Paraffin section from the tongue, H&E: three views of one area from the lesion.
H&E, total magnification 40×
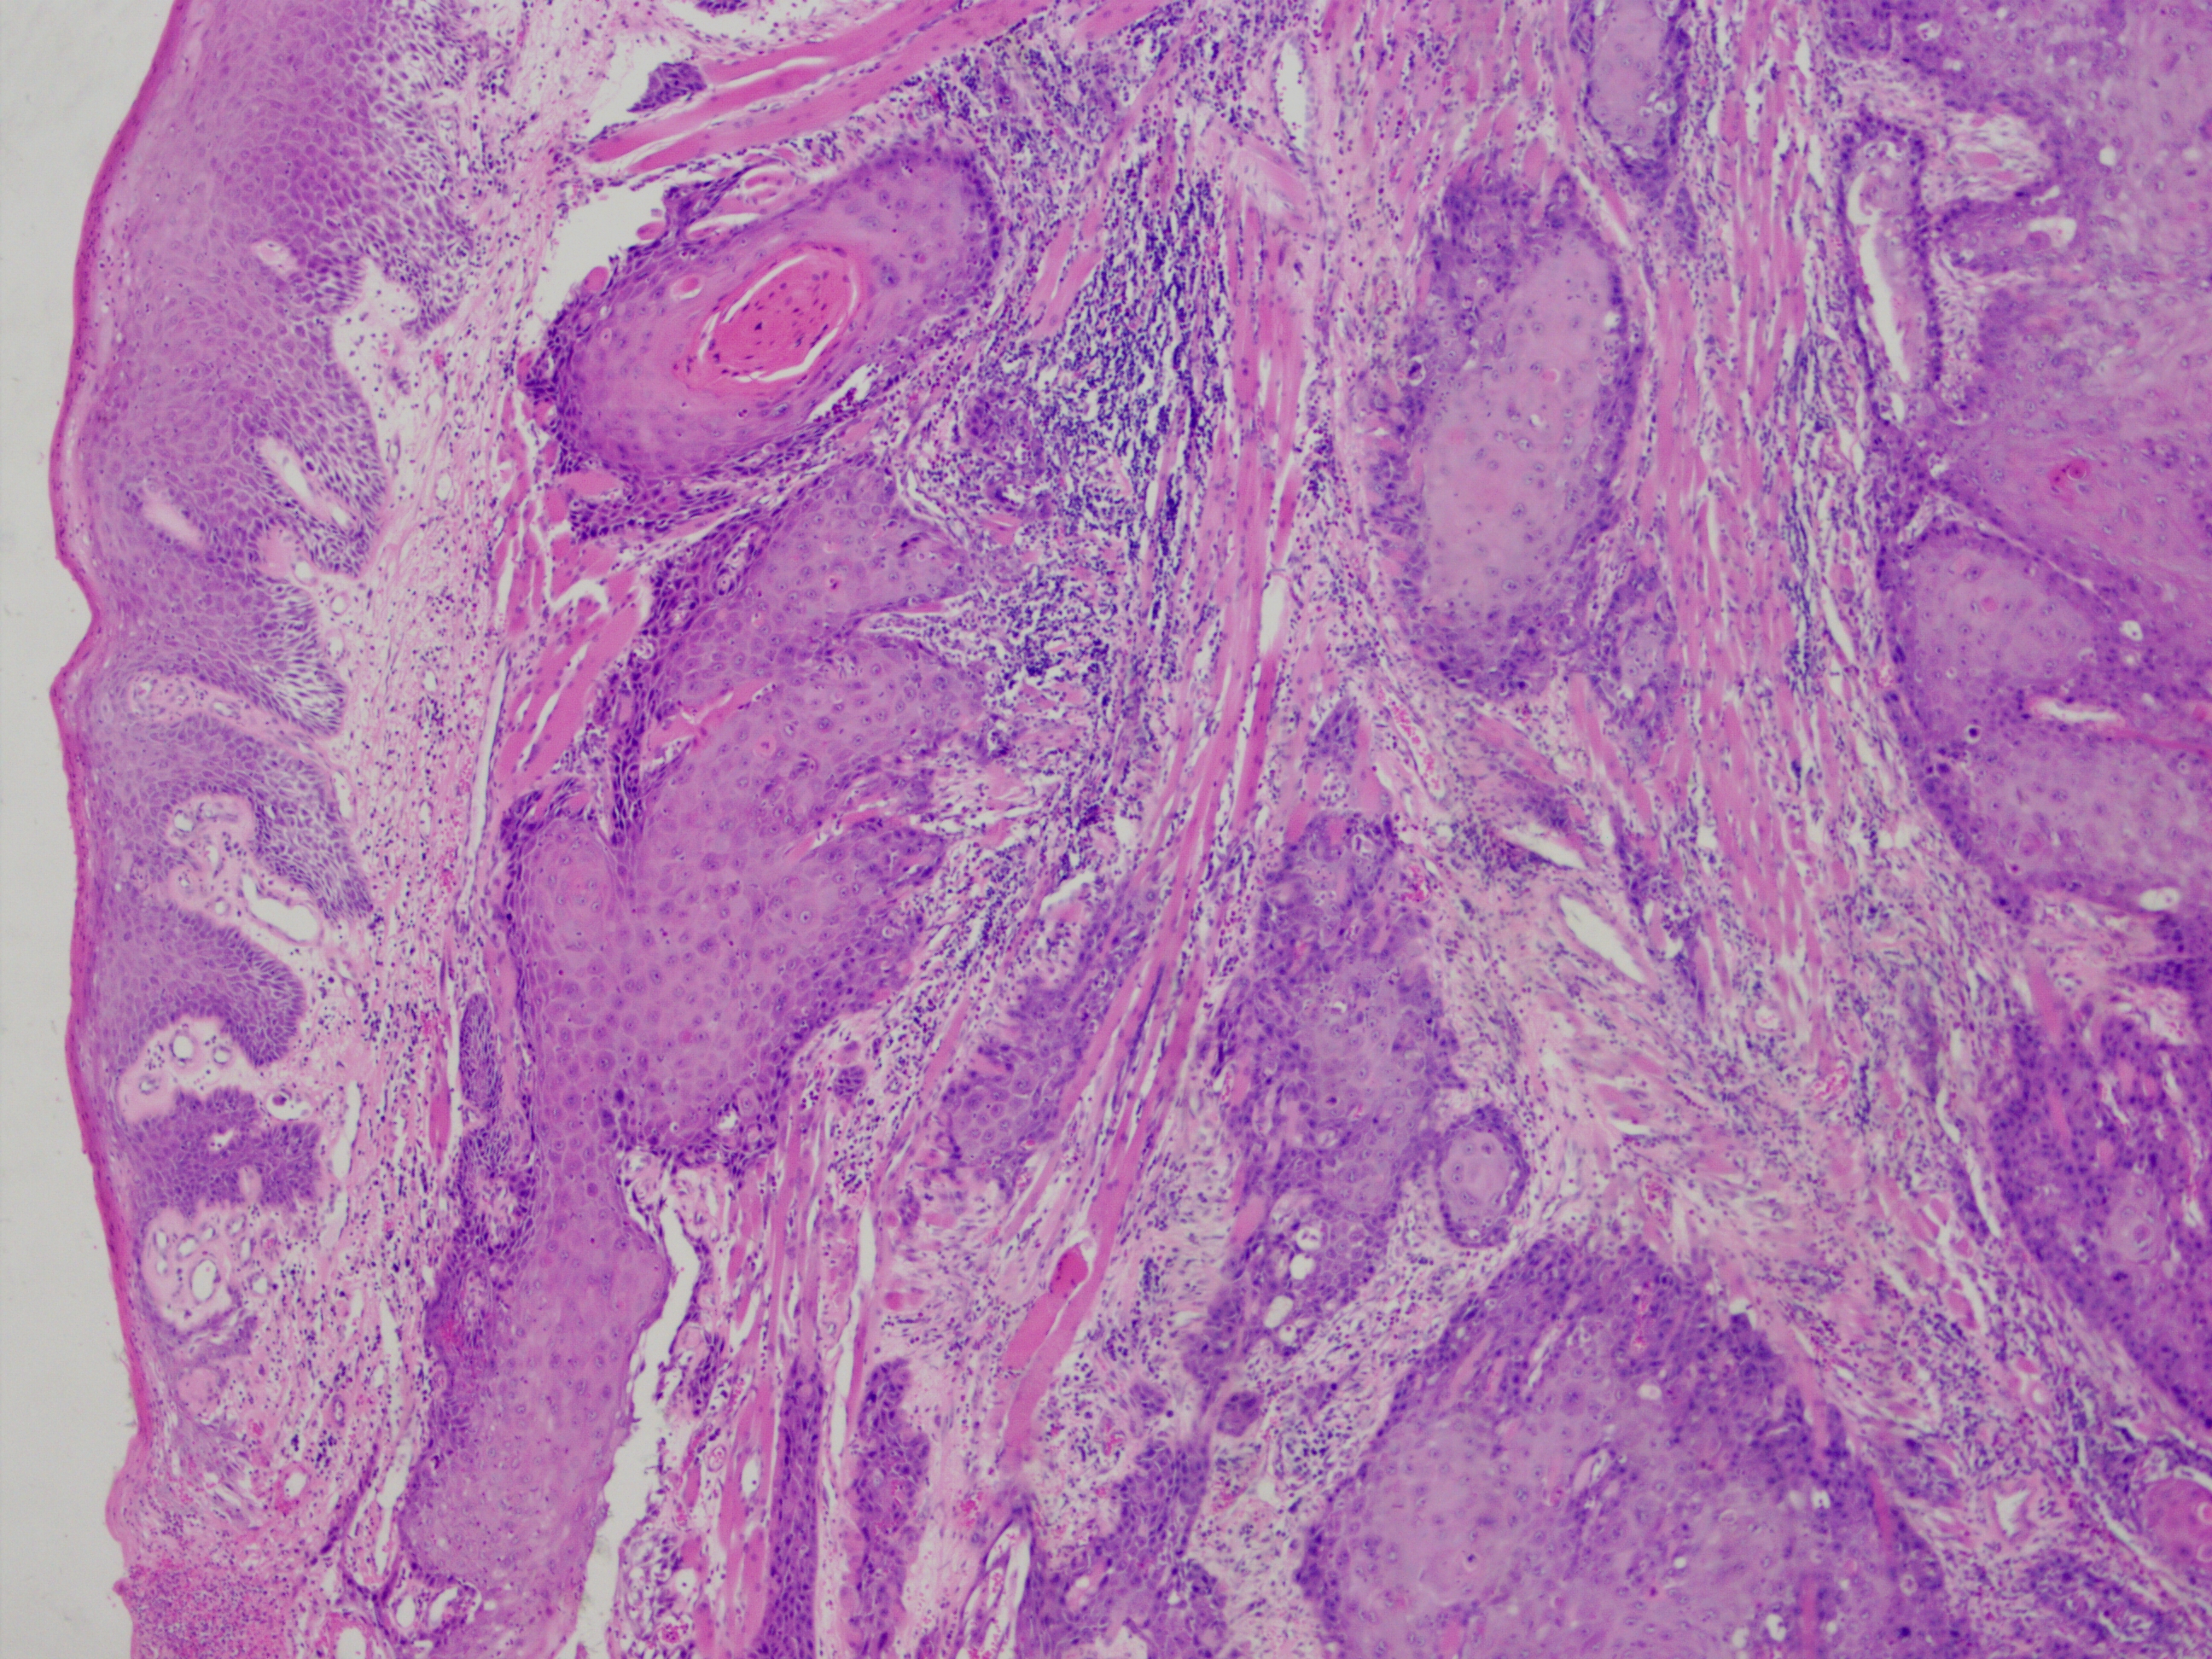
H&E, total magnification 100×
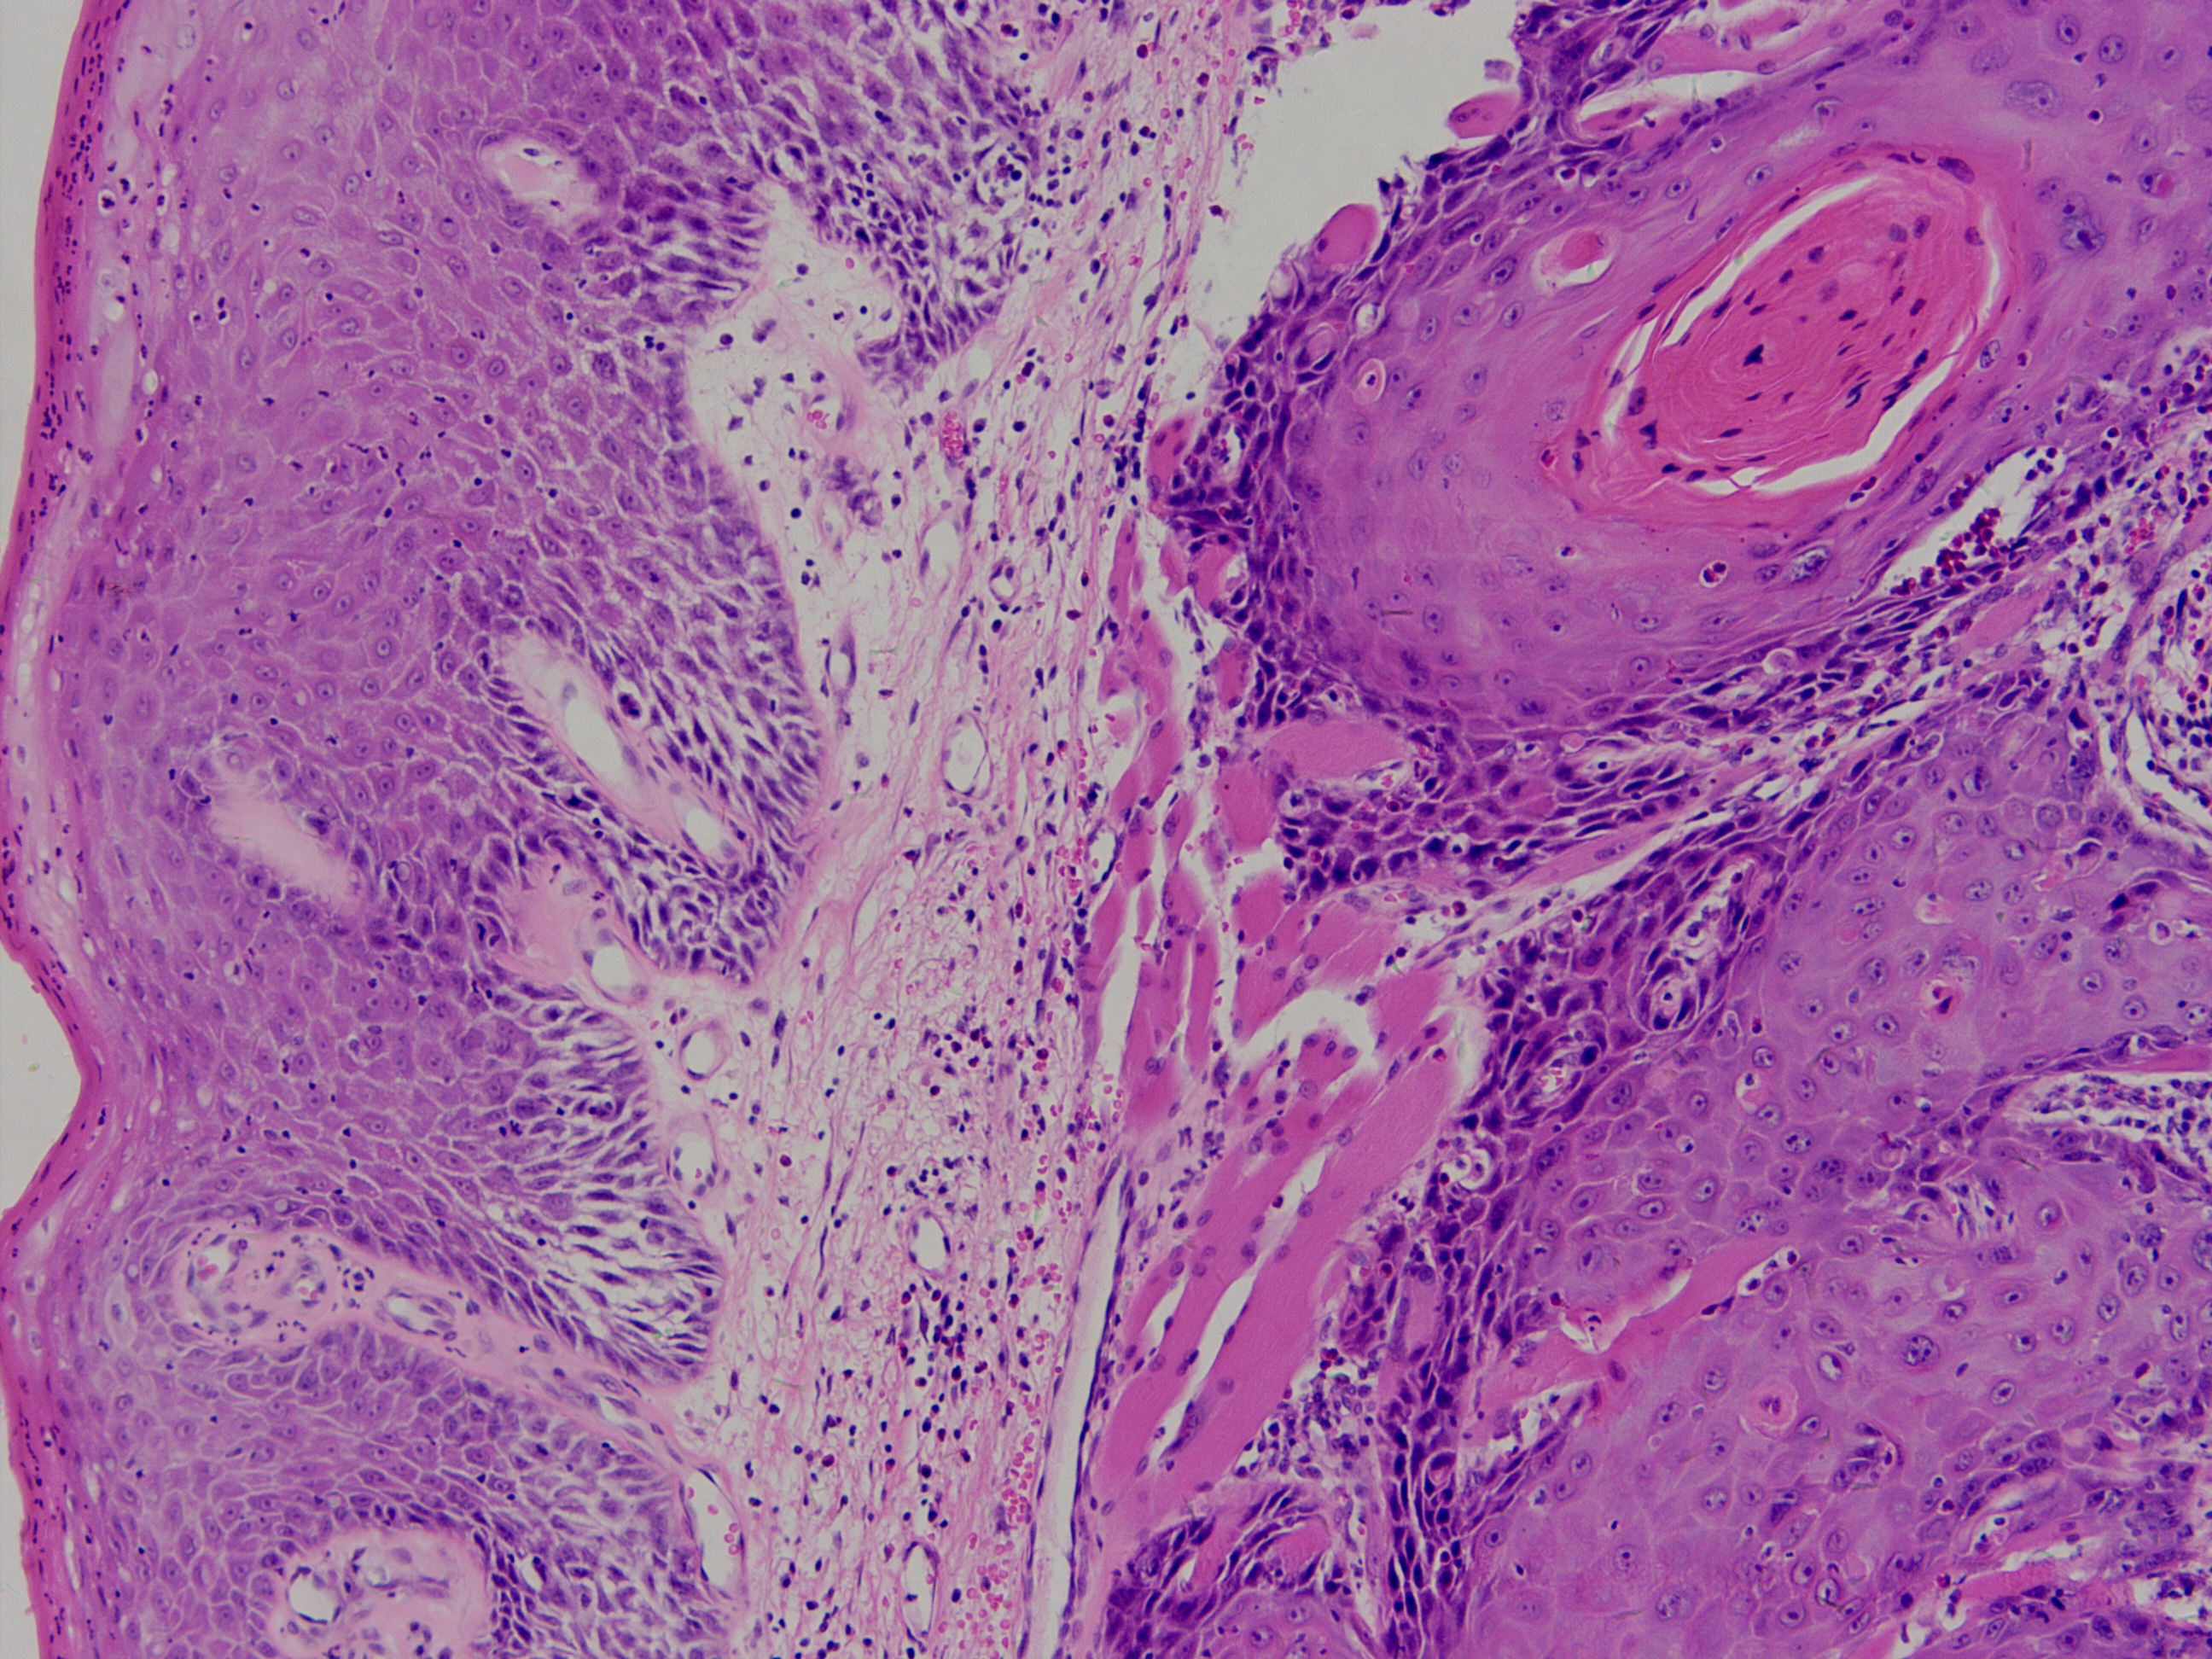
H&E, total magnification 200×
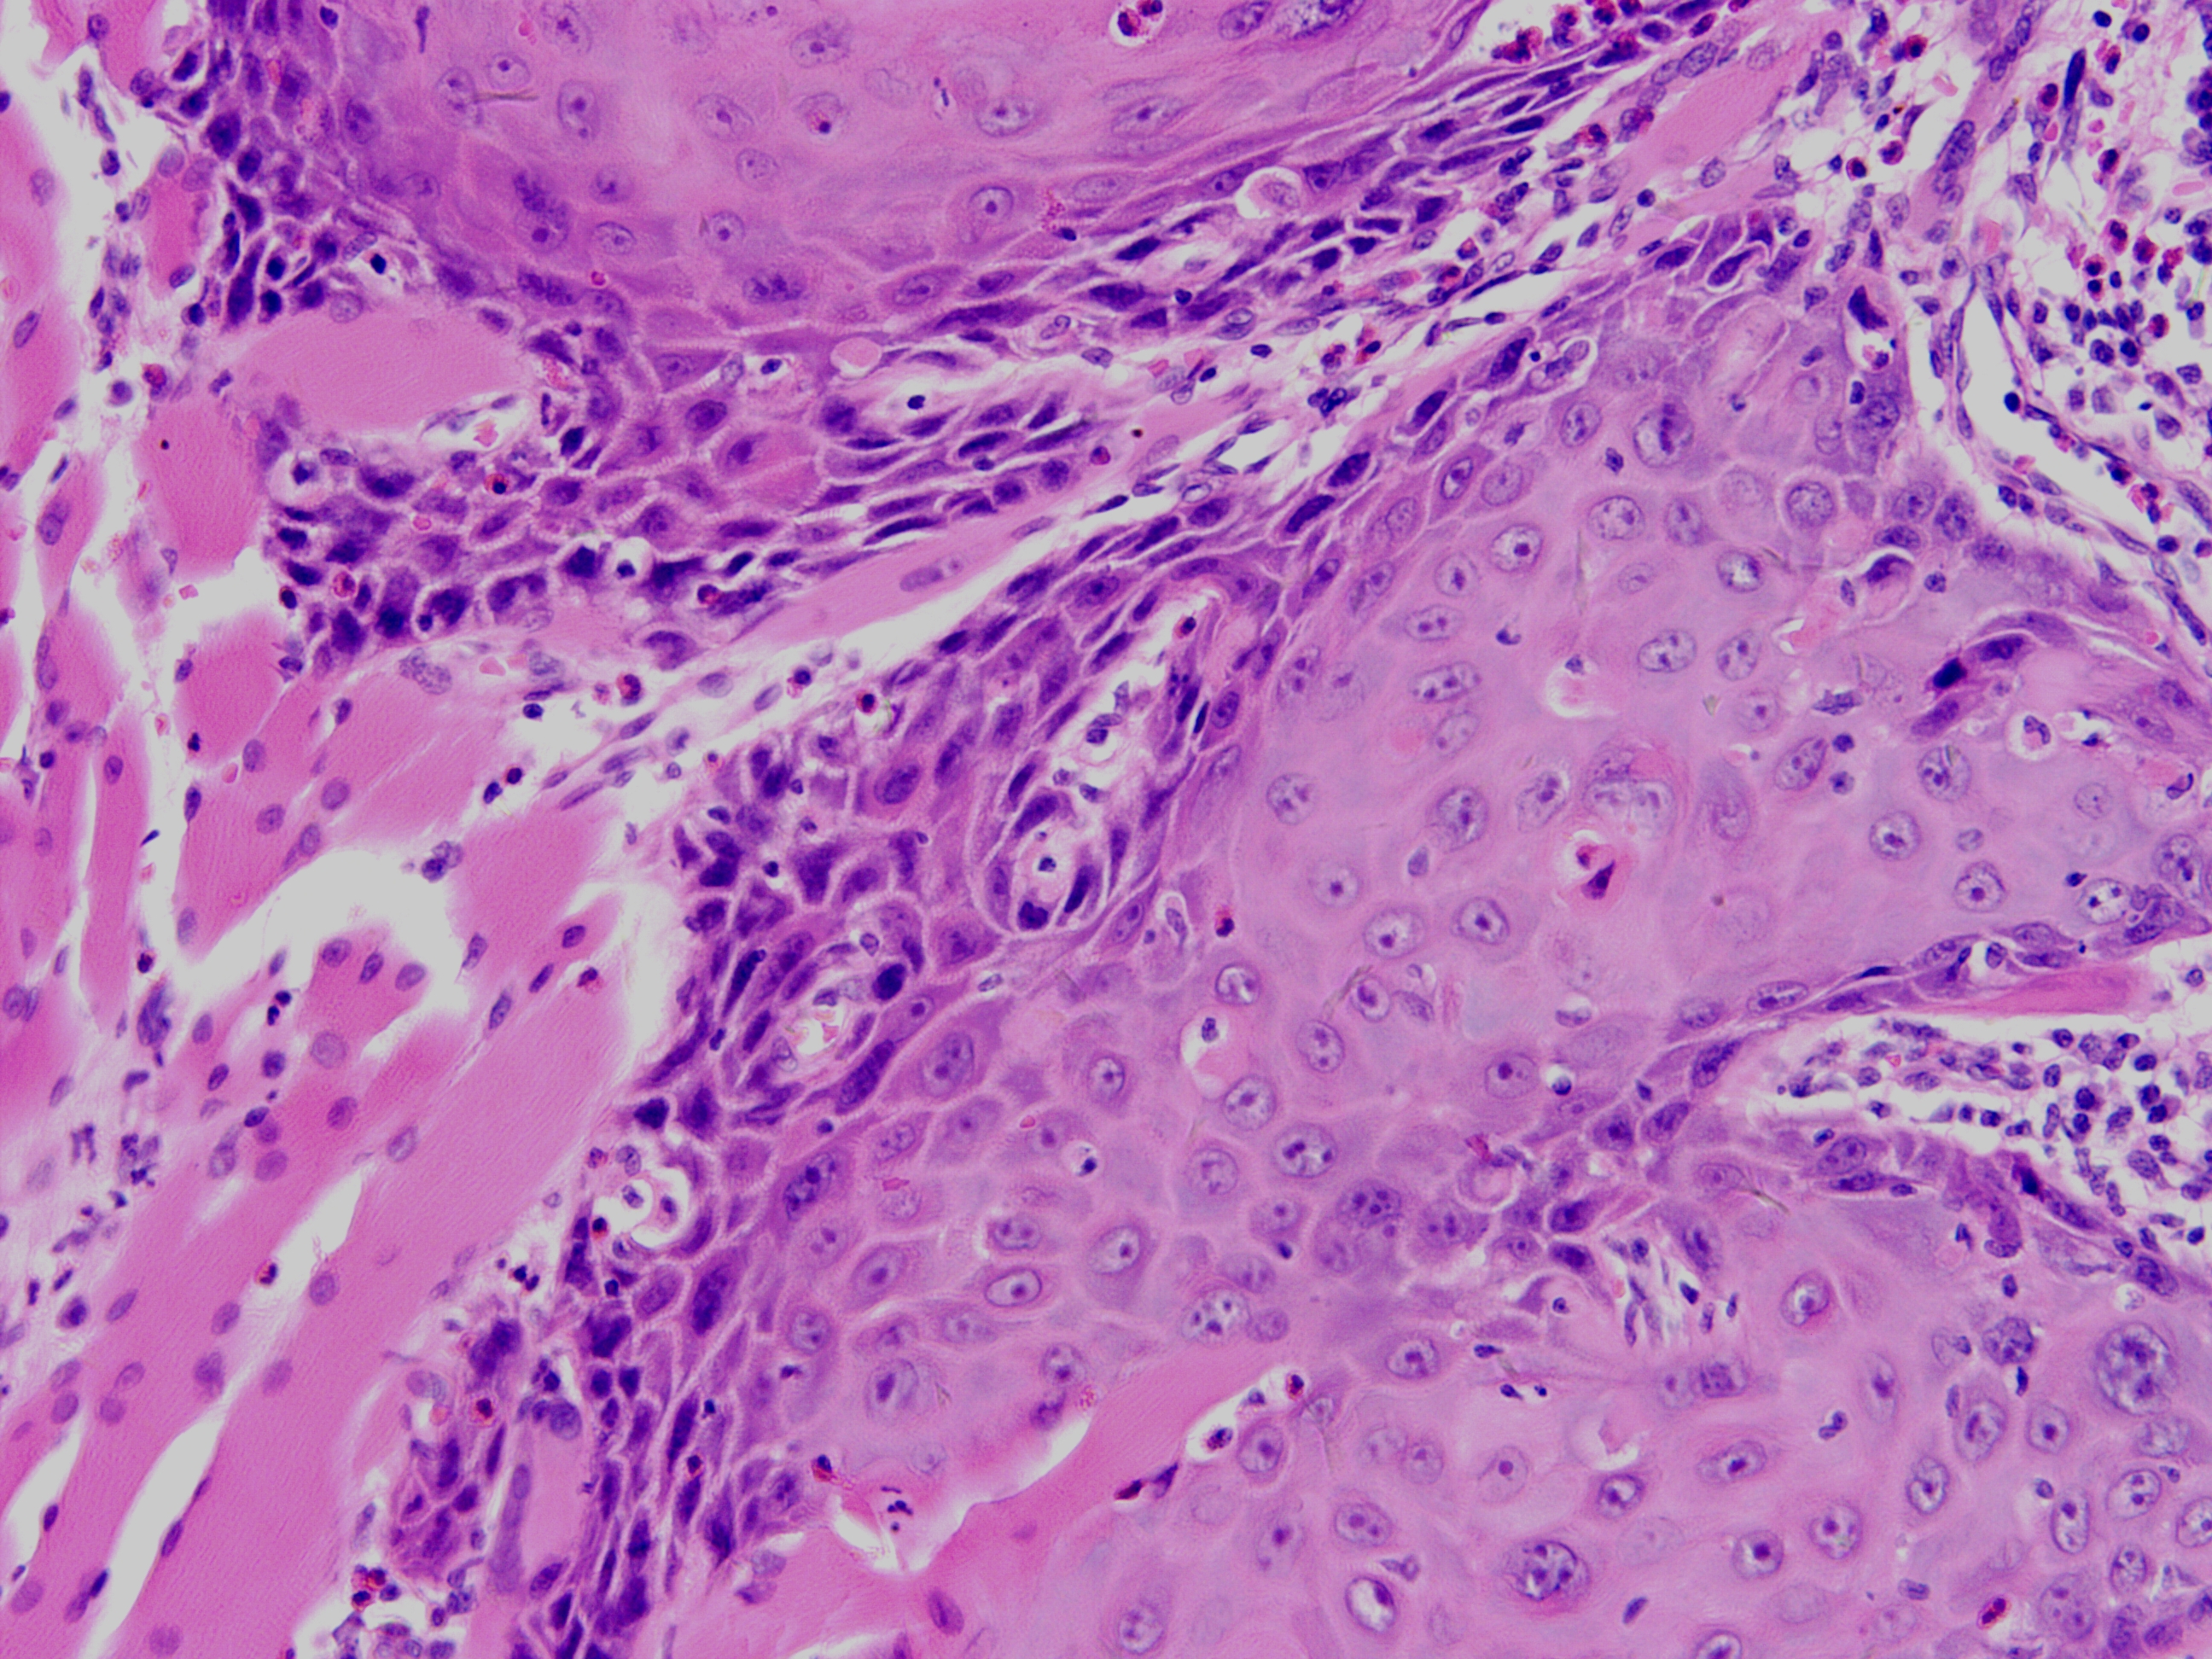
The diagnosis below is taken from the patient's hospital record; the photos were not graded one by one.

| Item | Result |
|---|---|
| Diagnosis | oral squamous cell carcinoma |
| Histologic grade | well differentiated |